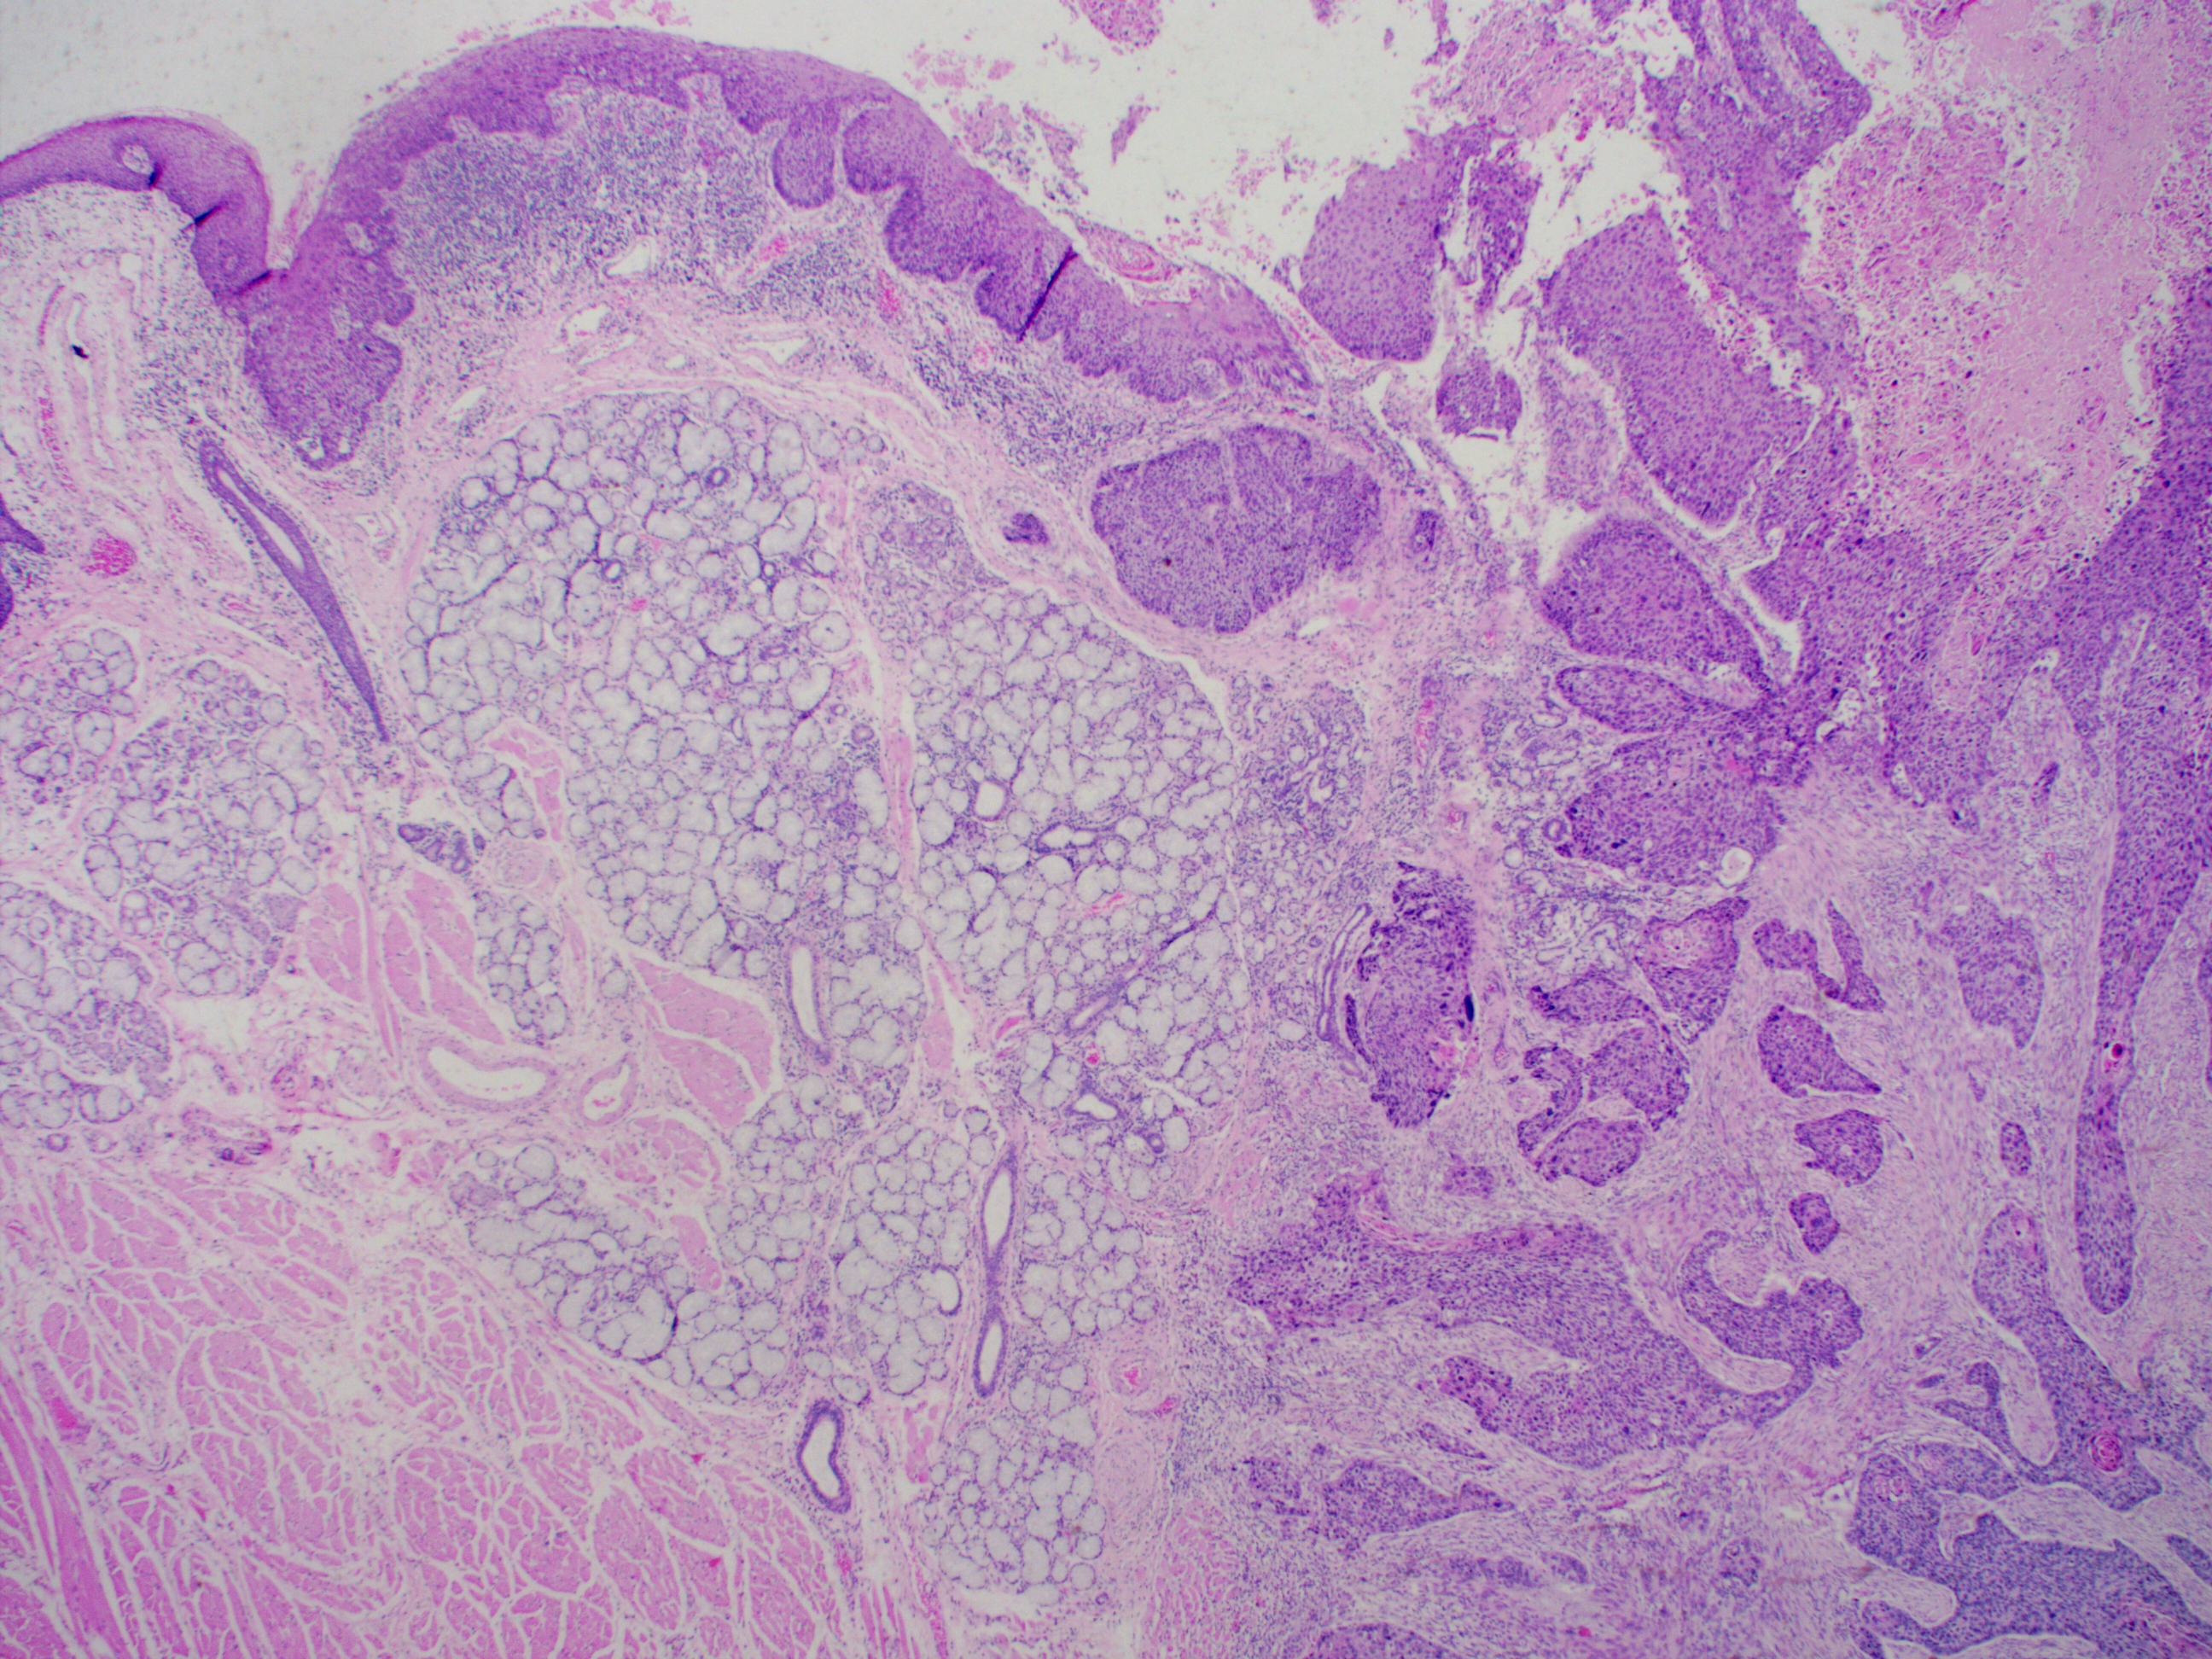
(H&E, total magnification 20×)
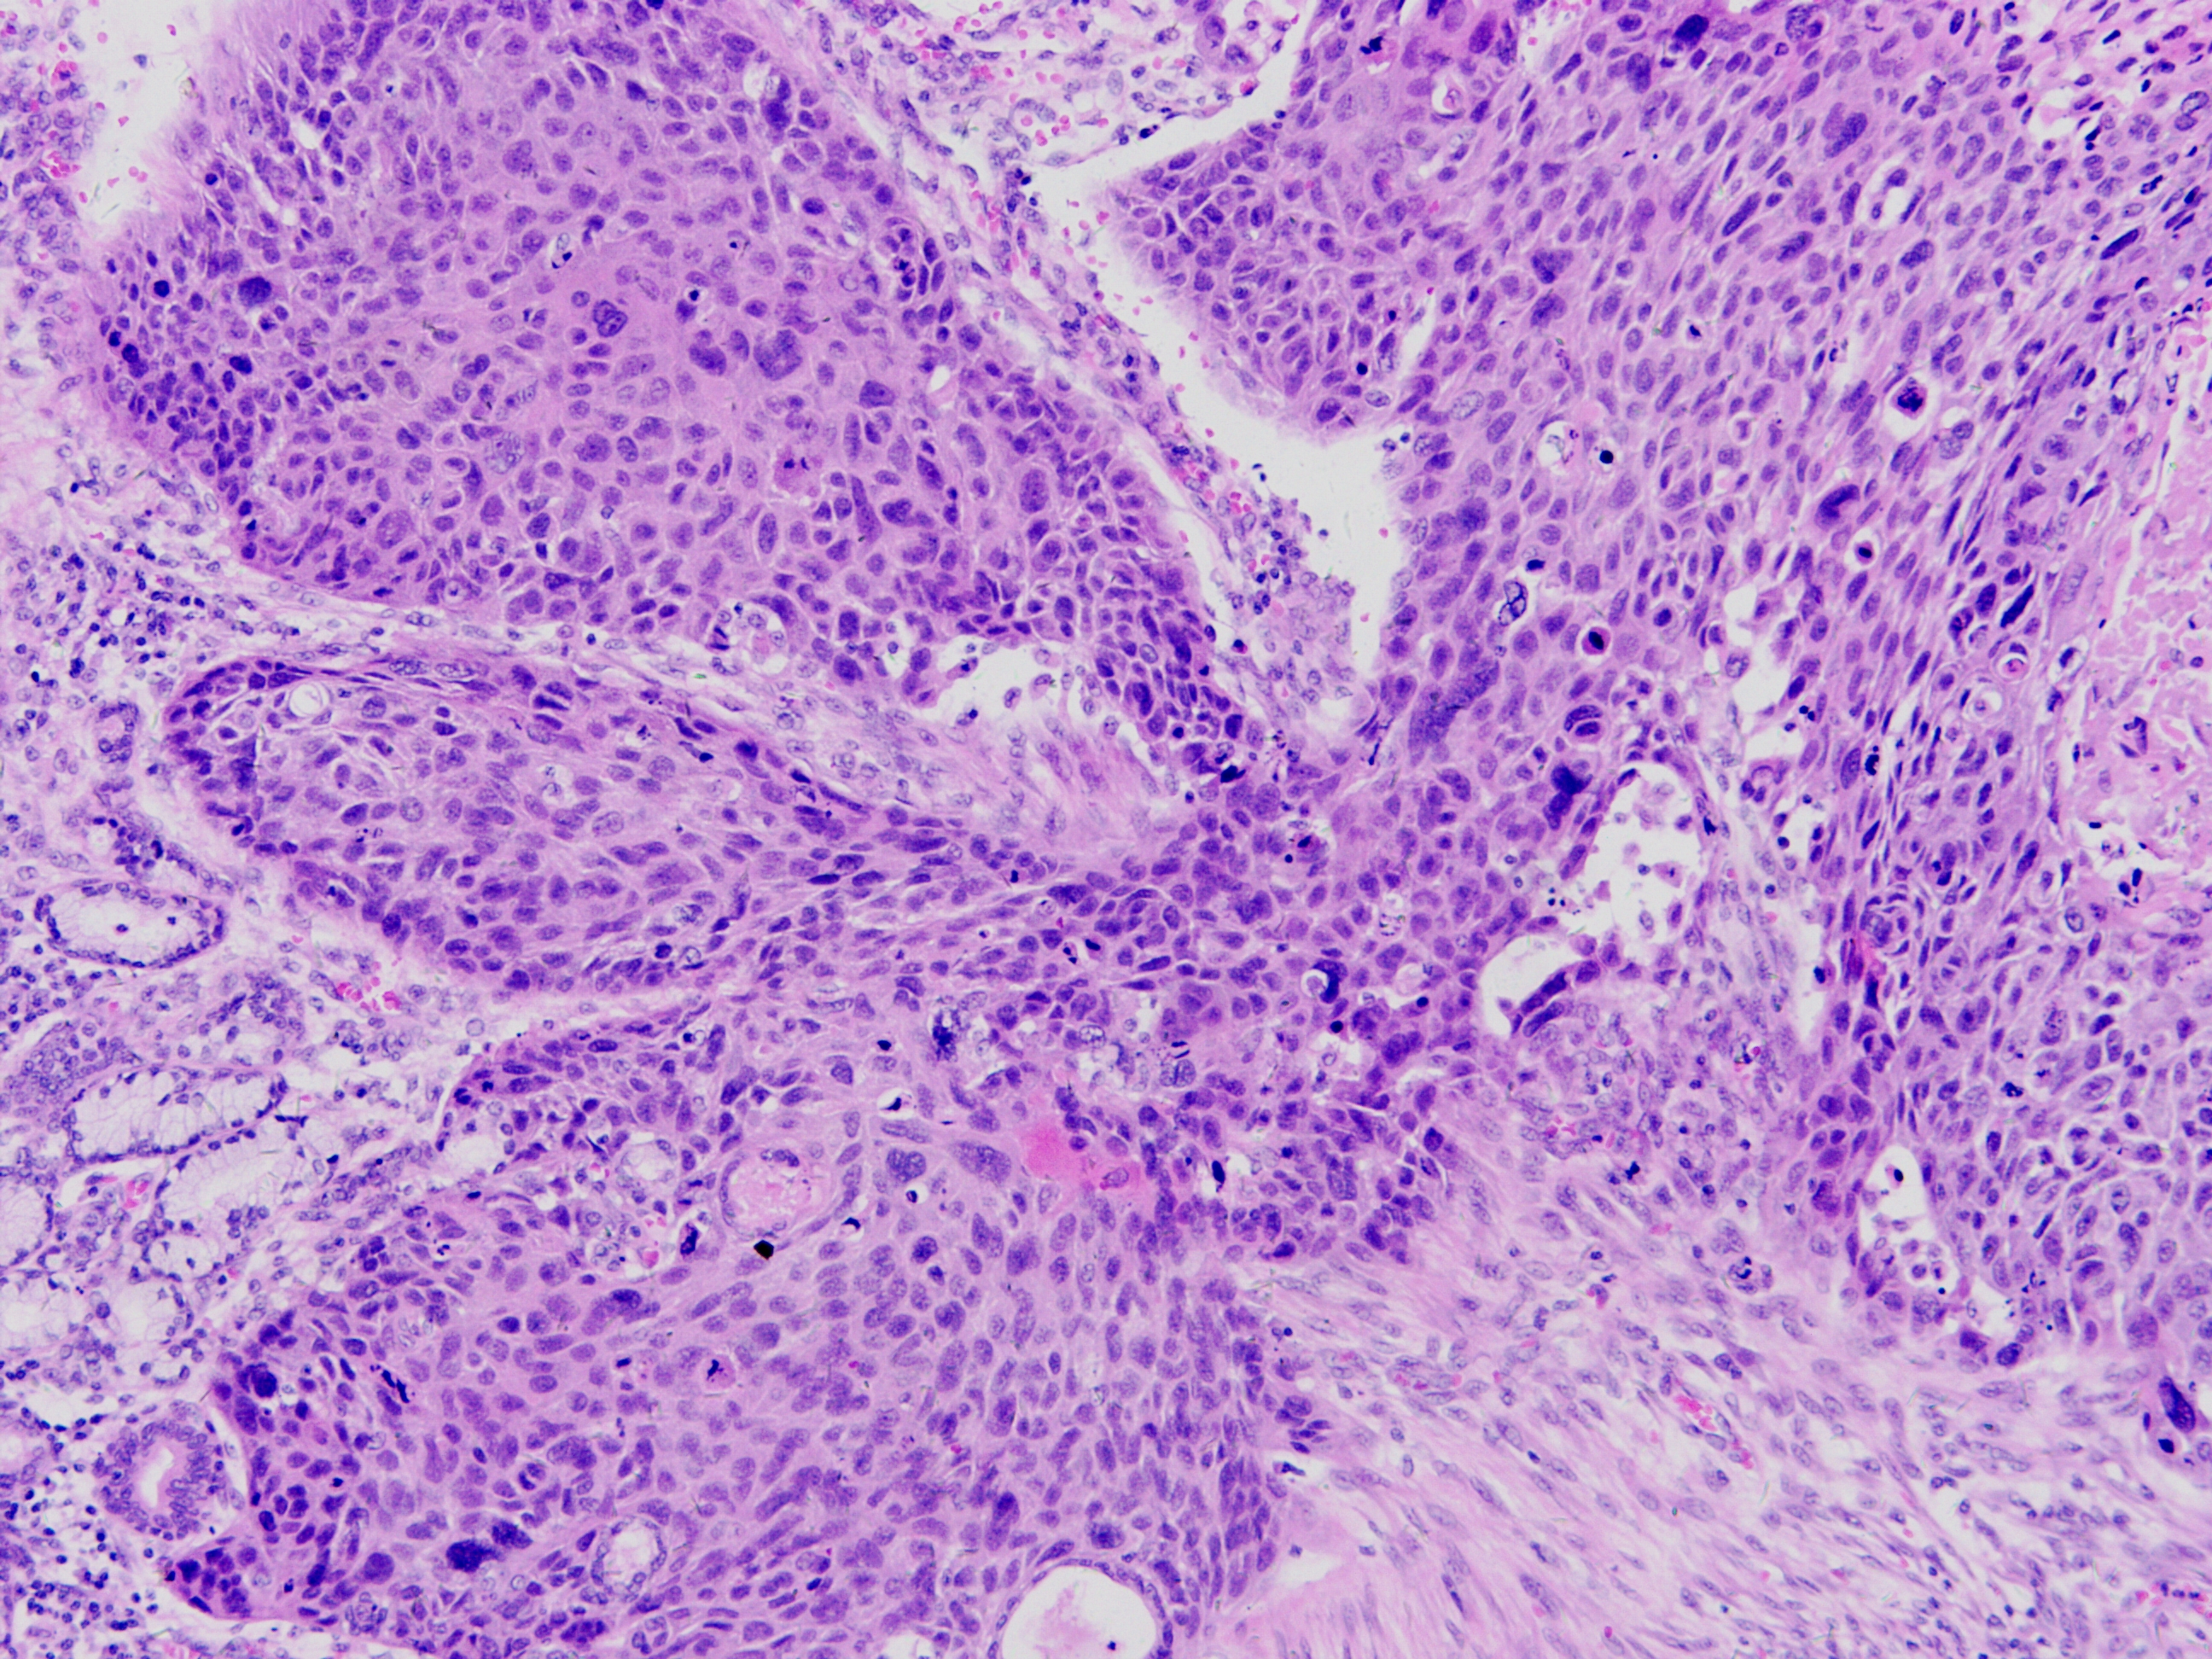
(H&E, total magnification 100×)
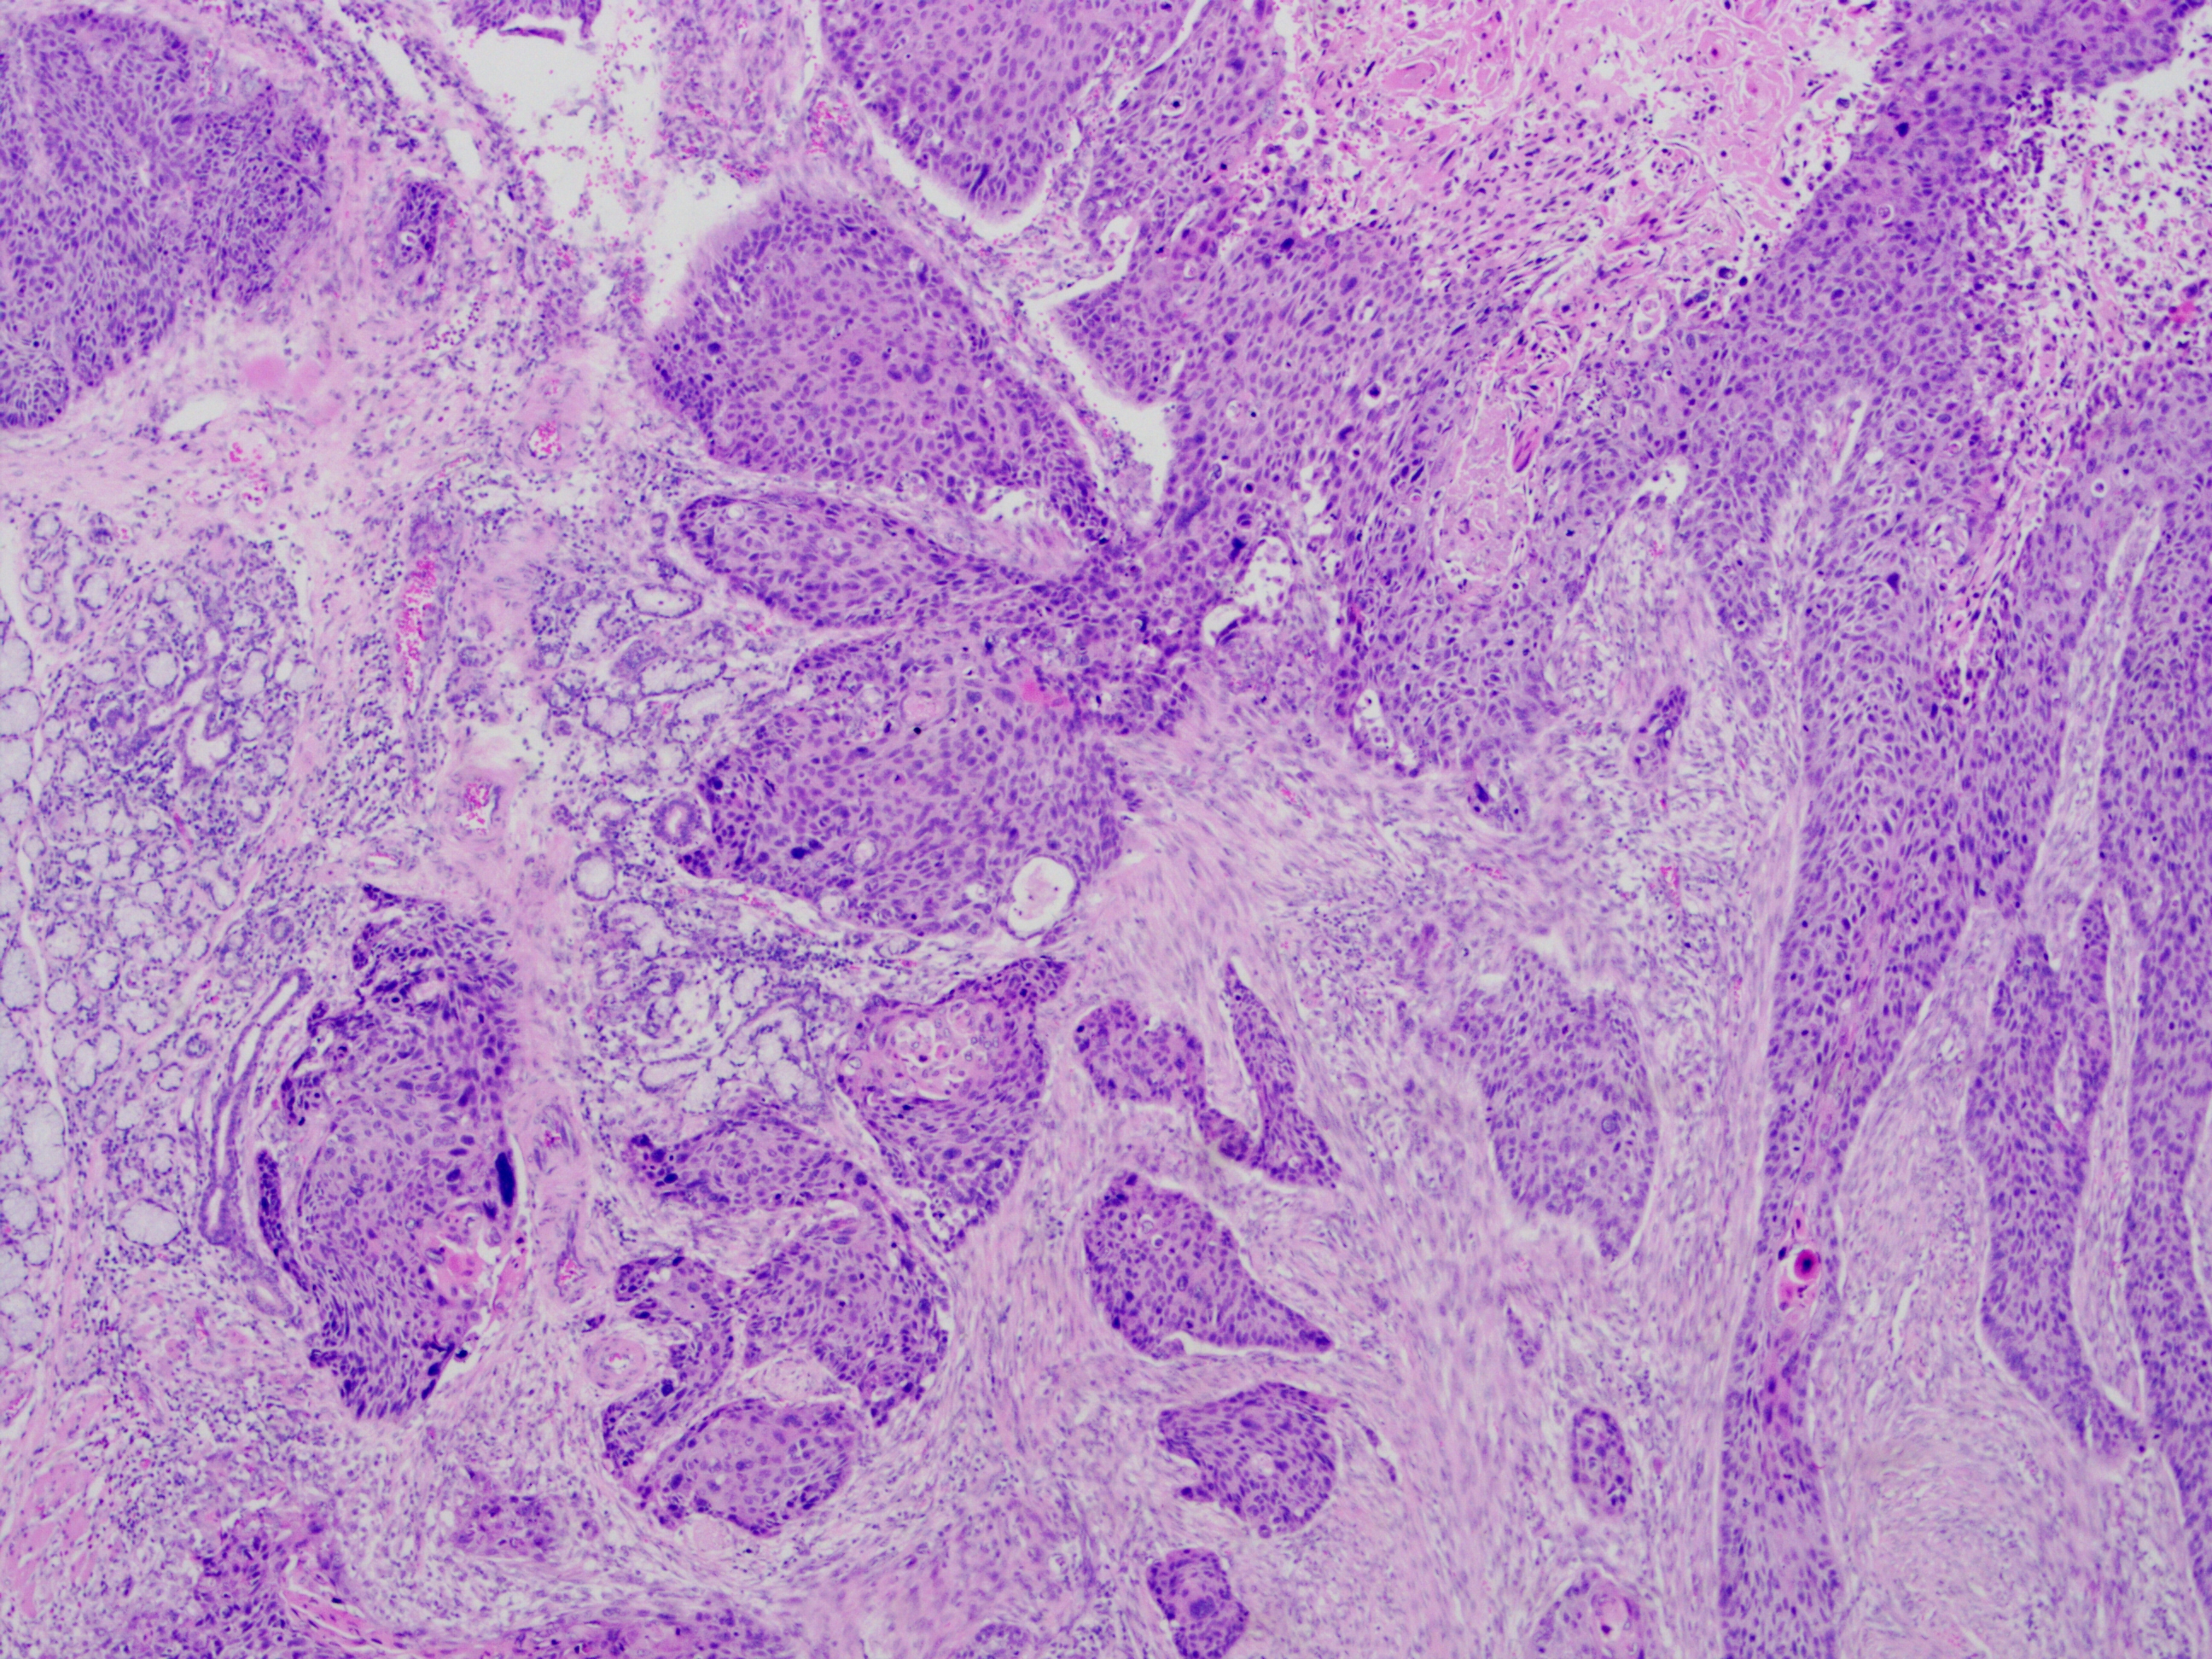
(H&E, total magnification 40×)
Paraffin section from the oropharynx or palate, H&E: three microscope photos from the lesion.
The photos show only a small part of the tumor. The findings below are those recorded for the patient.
The tumor was diagnosed as poorly differentiated squamous cell carcinoma. The patient's record lists metastasis to head and neck lymph nodes. No evidence of vascular invasion or perineural invasion (PNI) is recorded. The record gives the resection margin as clear of tumor.